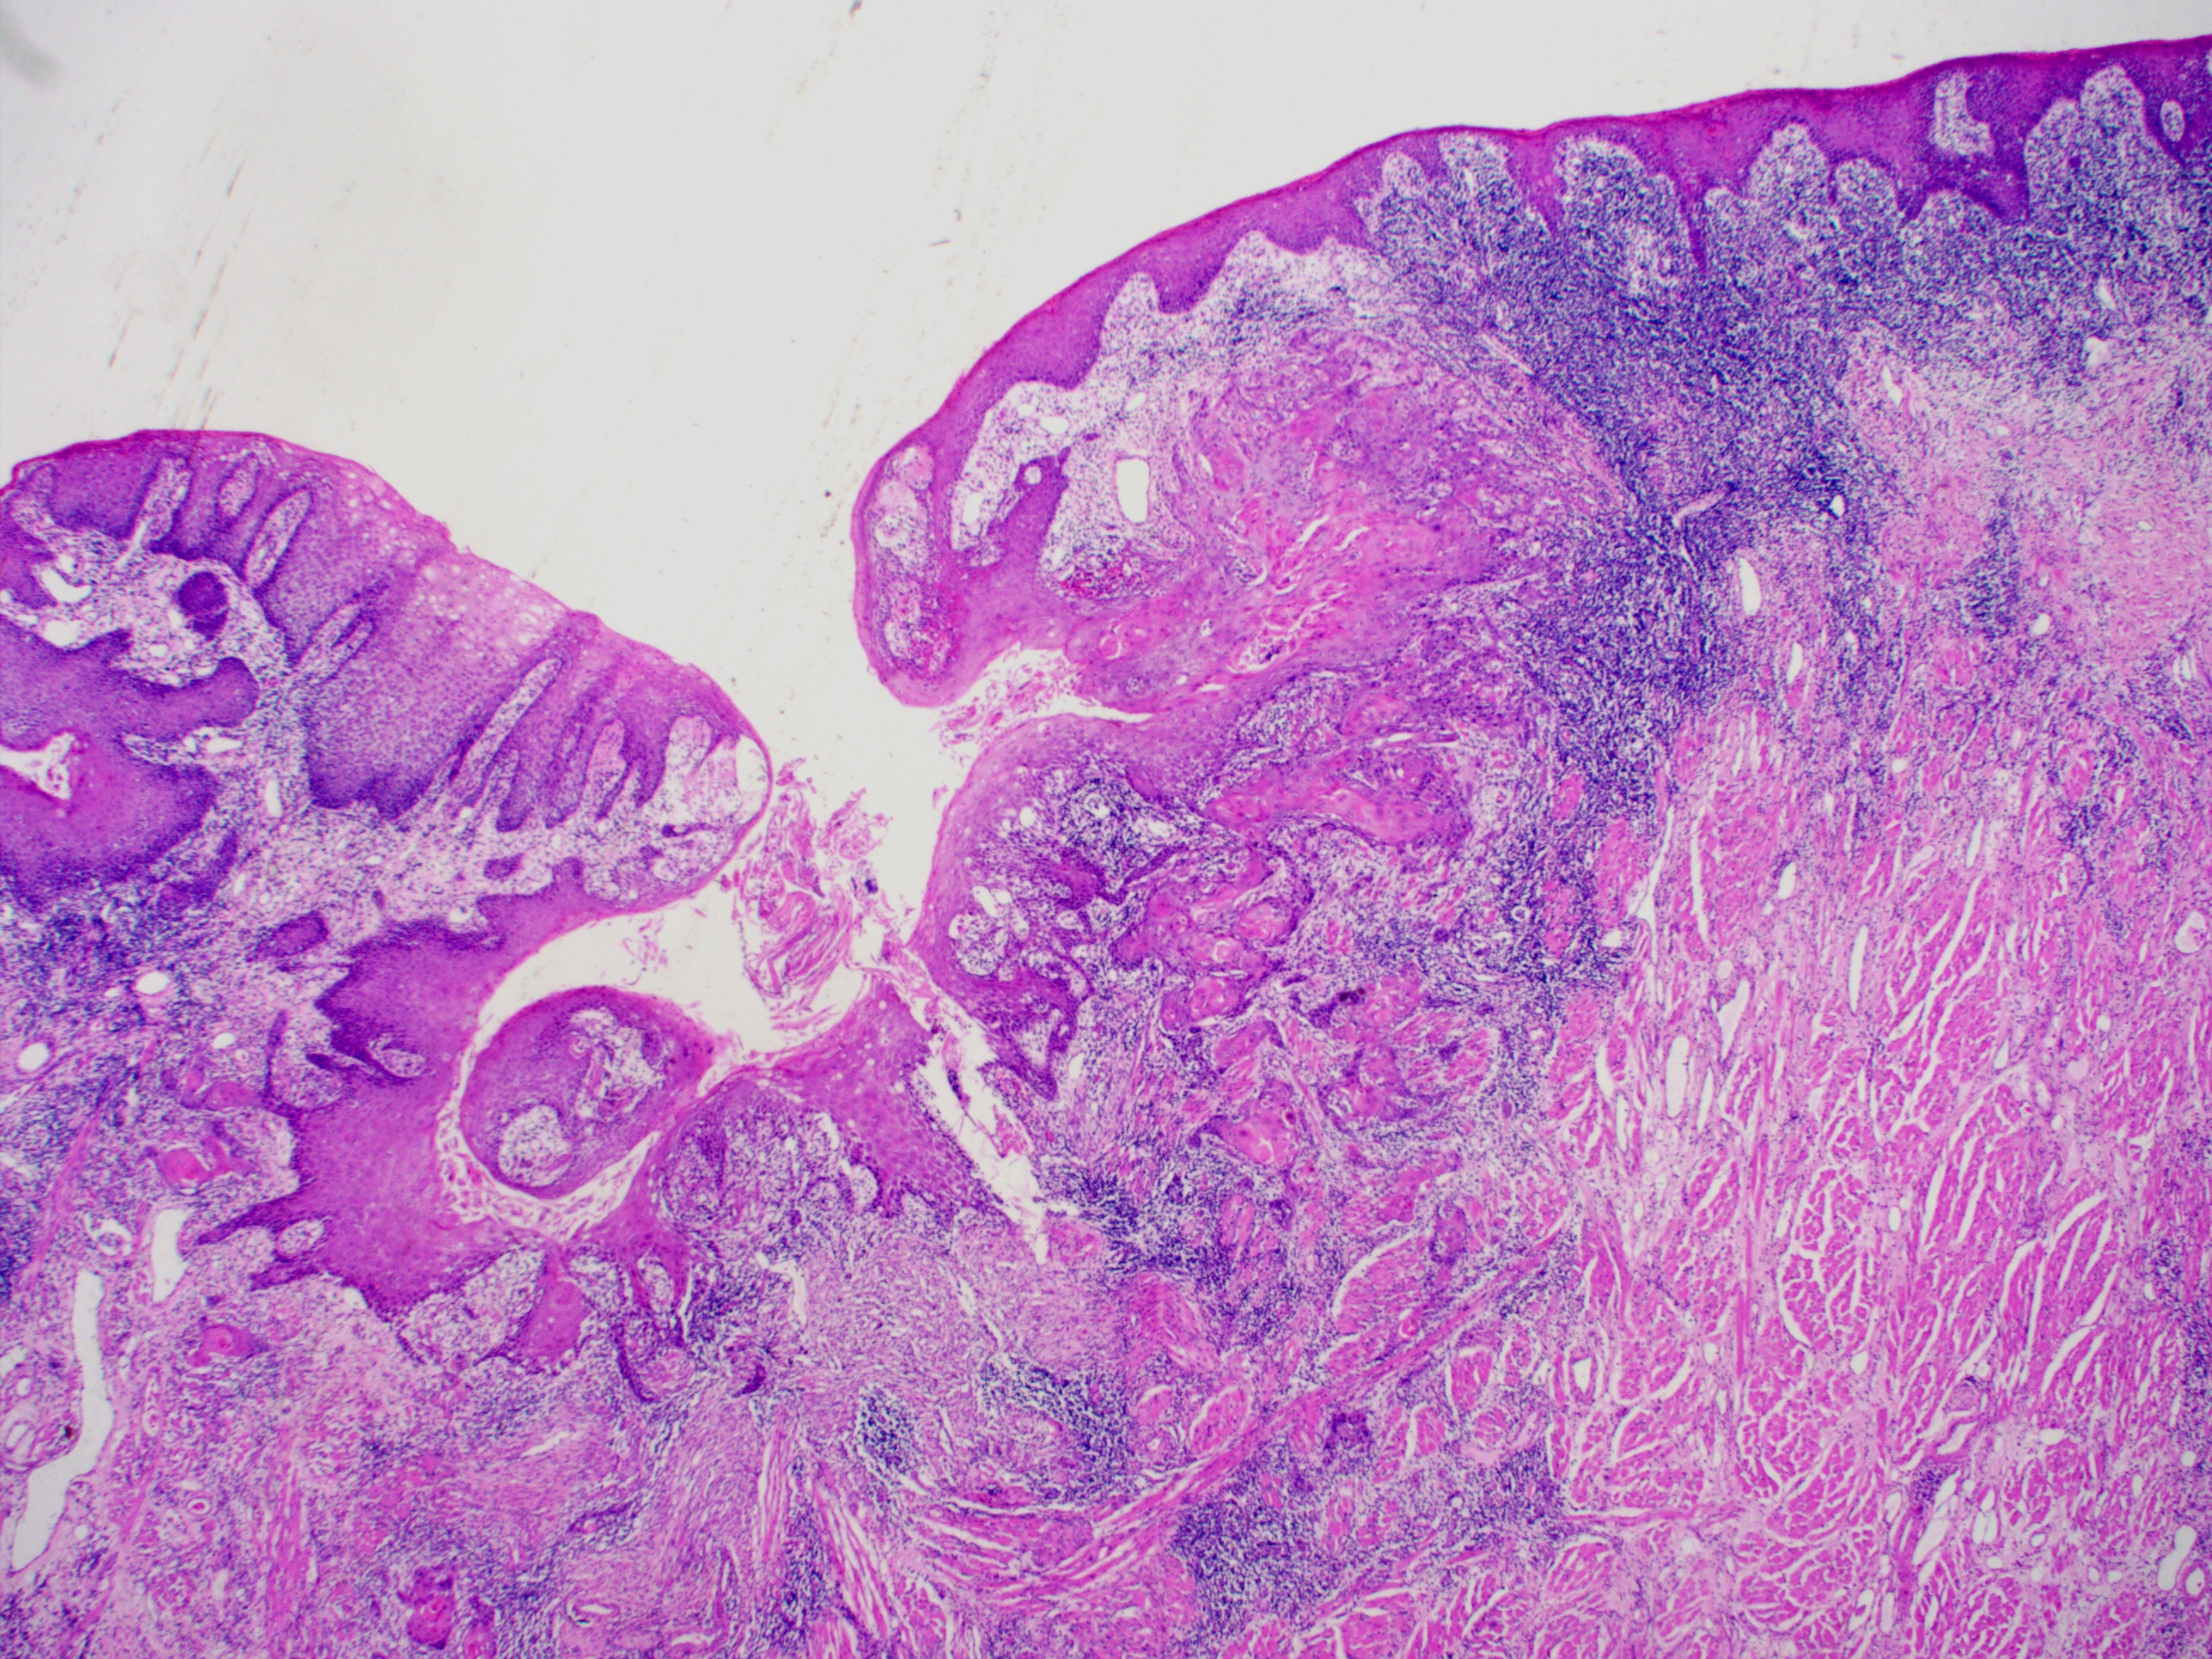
View 1: 2x objective.
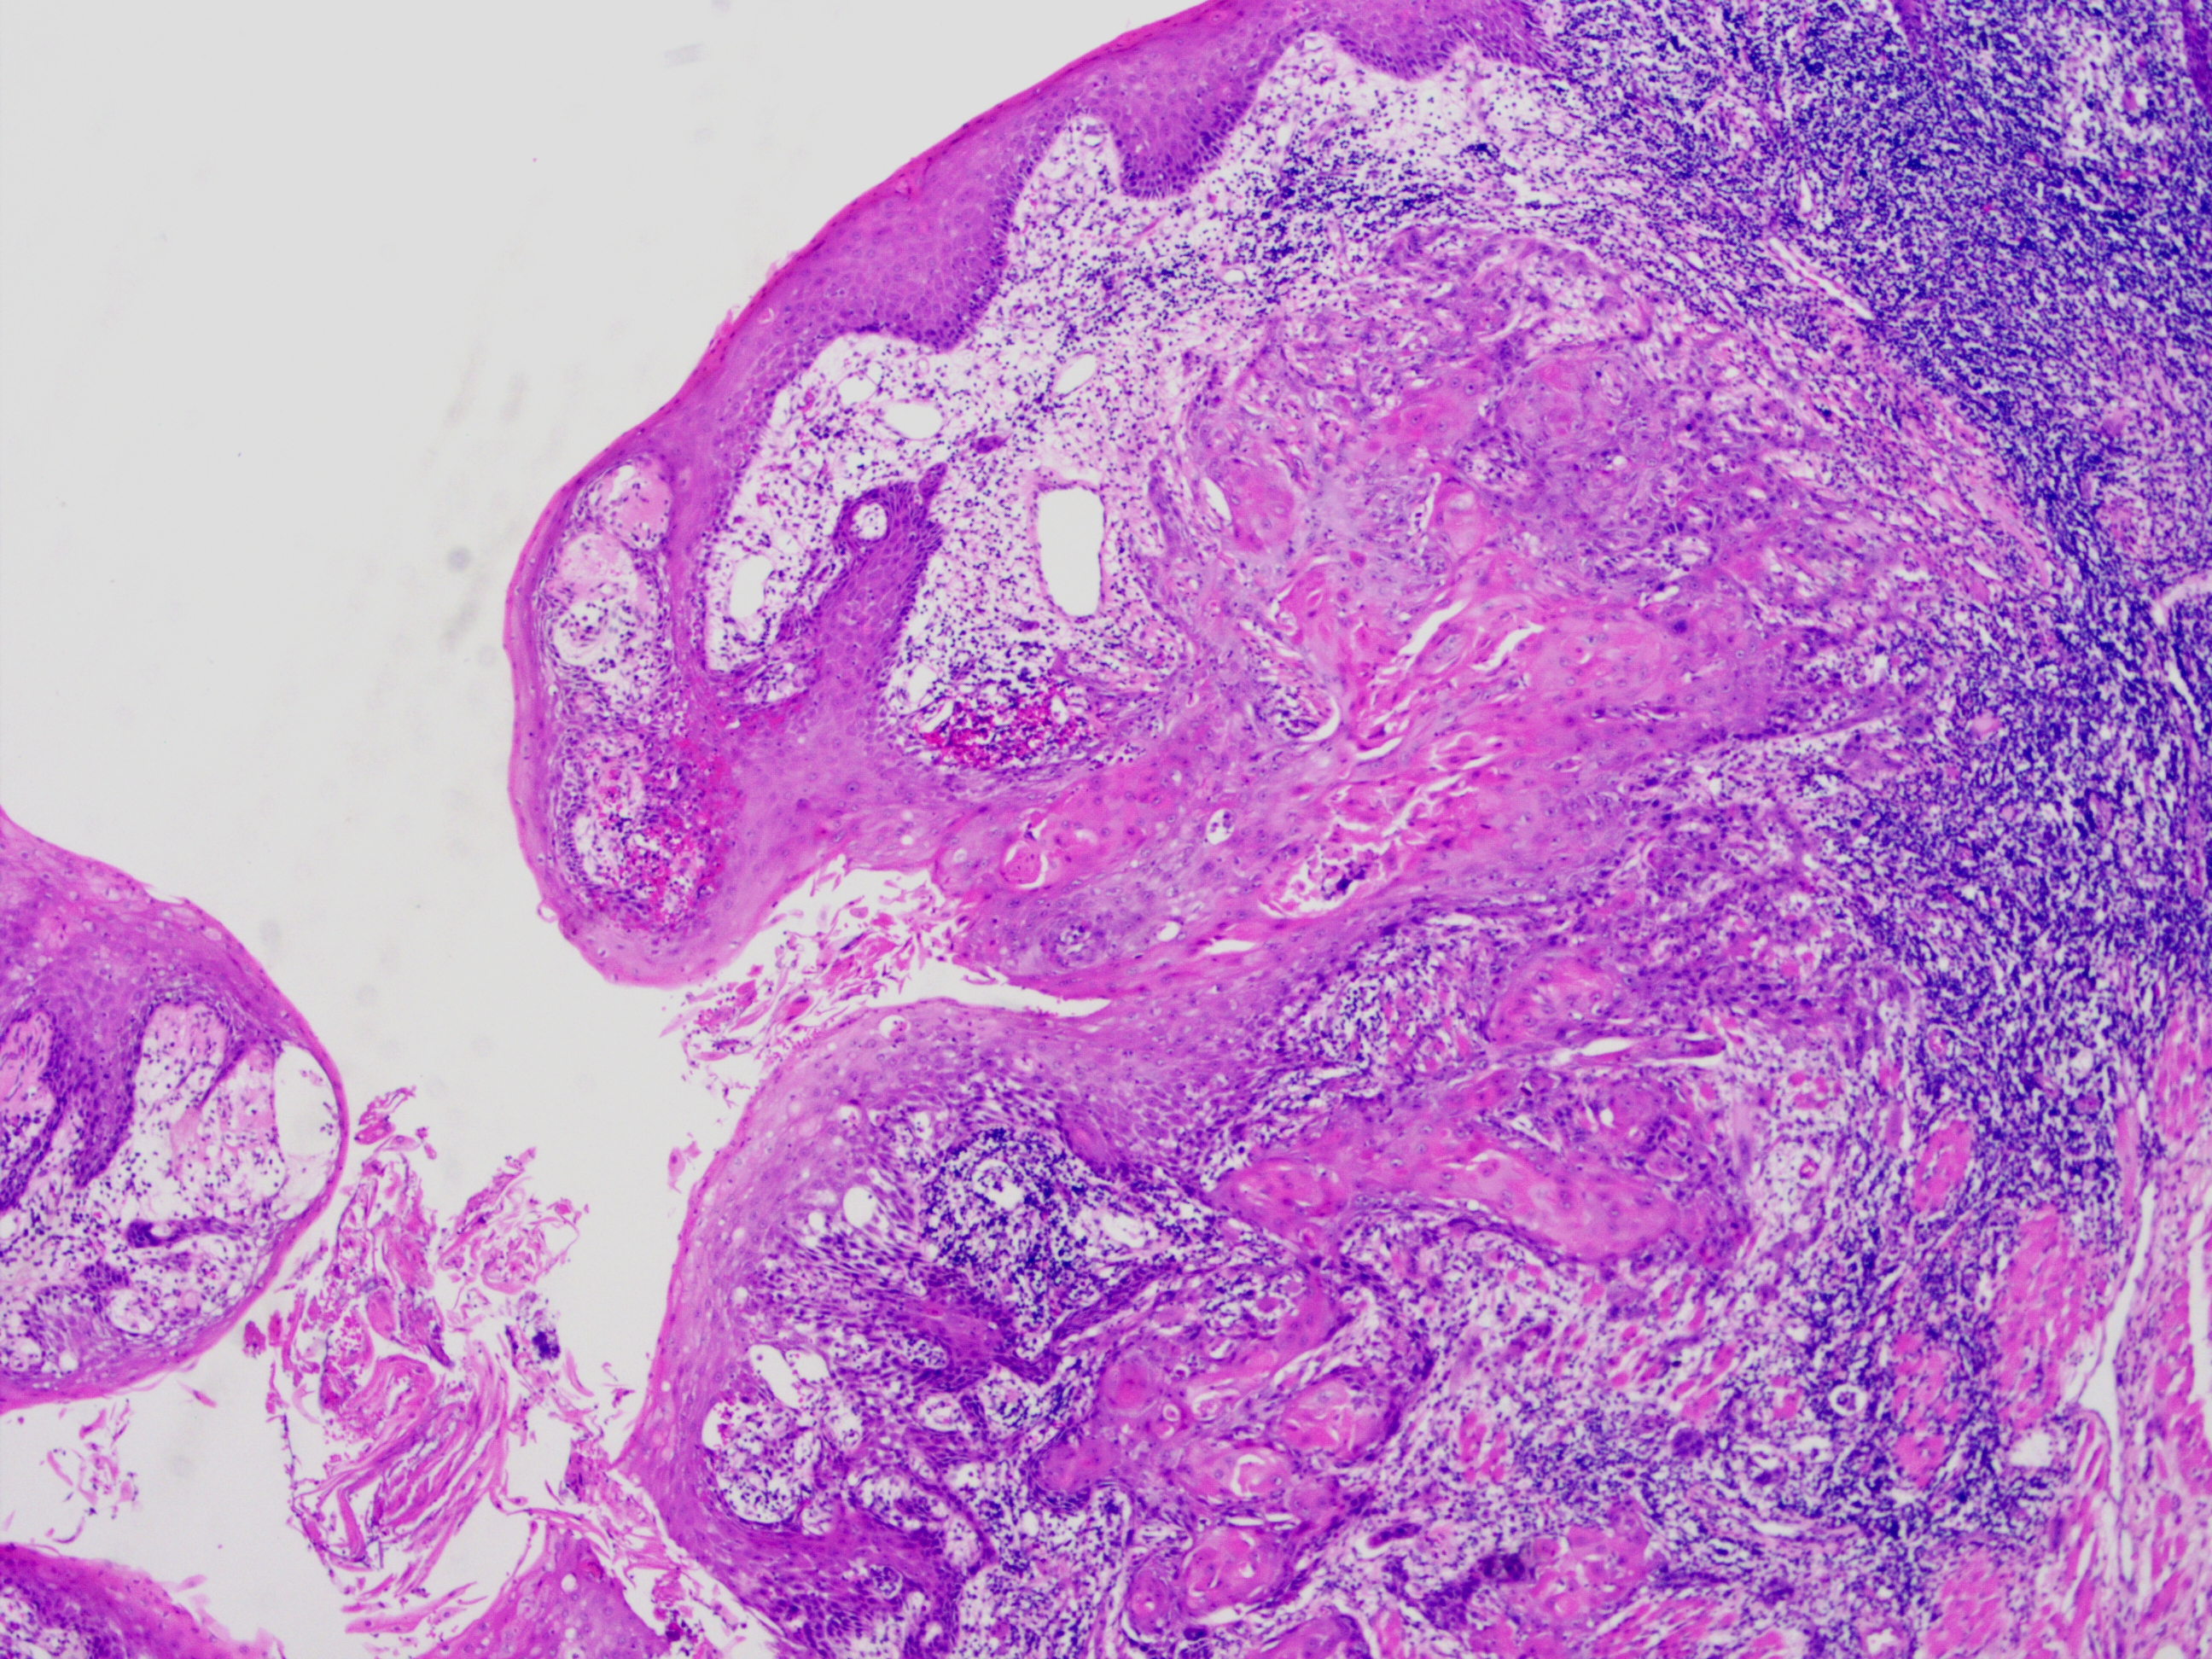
View 2: 4x objective.
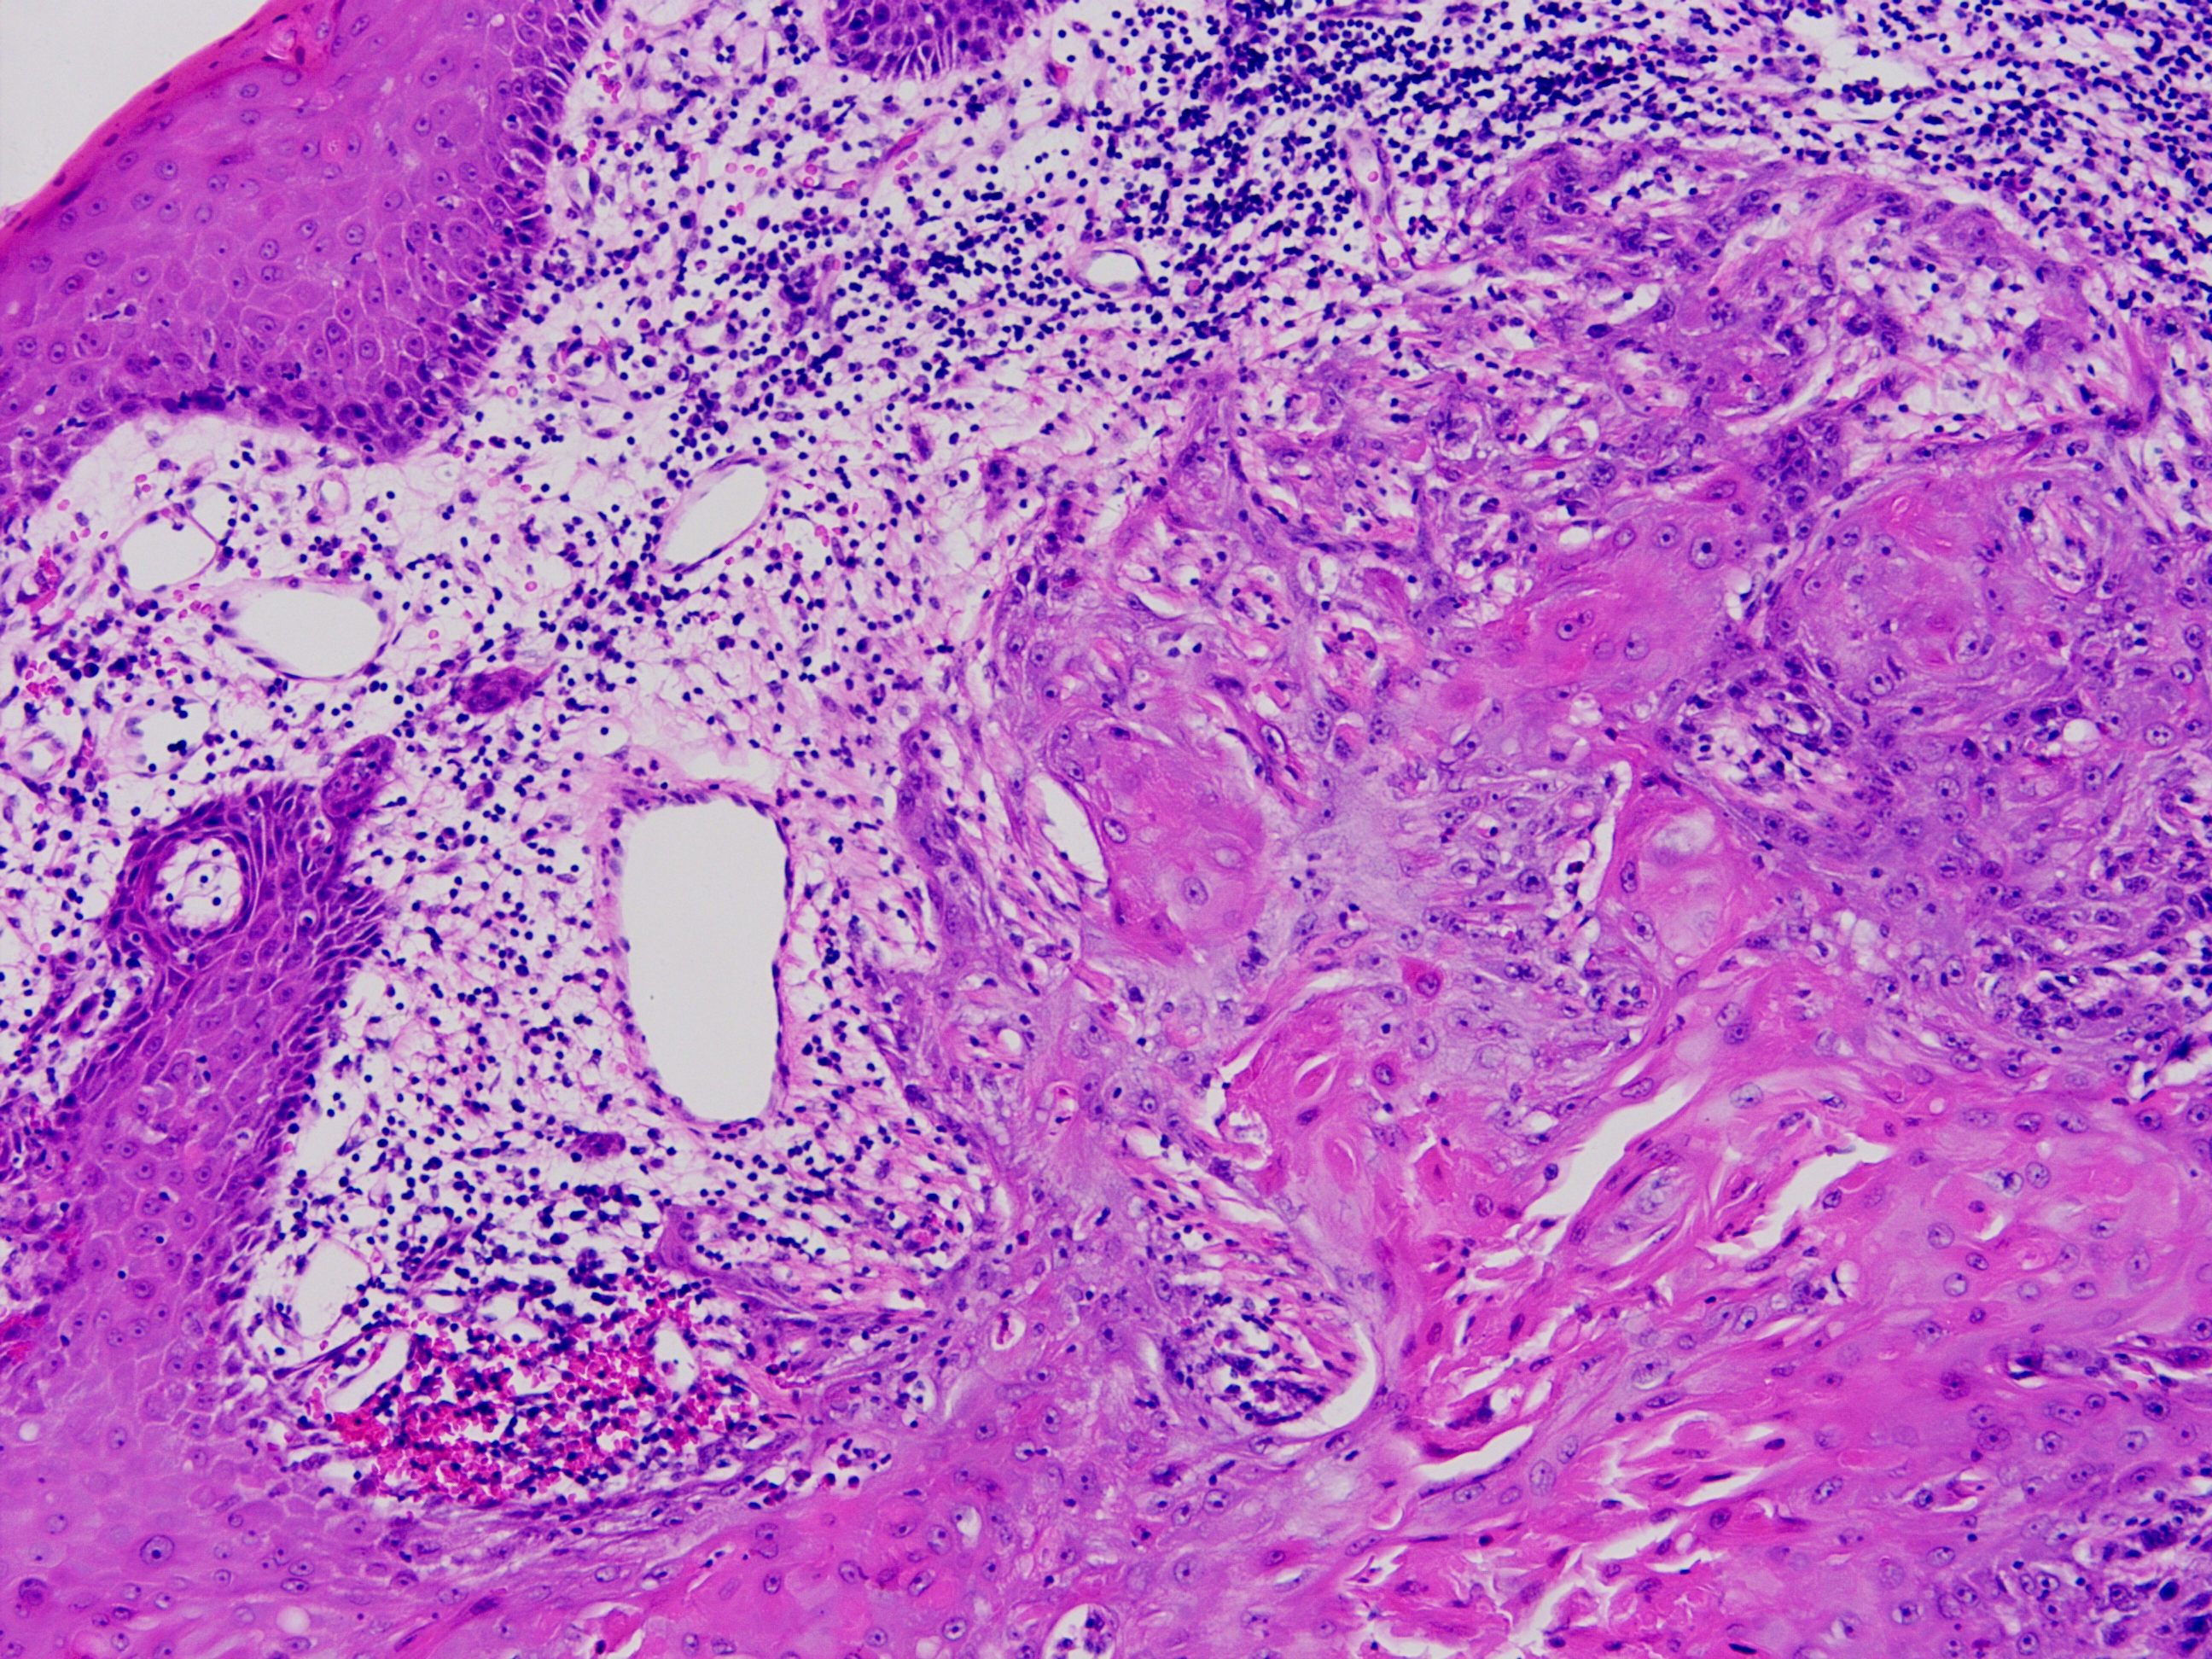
View 3: 10x objective.
Formalin-fixed, paraffin-embedded tissue from the tongue, stained with H&E; three views of one area from the lesion.
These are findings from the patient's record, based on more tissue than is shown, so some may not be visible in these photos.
{"diagnosis": "oral squamous cell carcinoma", "differentiation": "moderately differentiated", "recorded_in_chart": {"vascular_invasion": false, "perineural_invasion": true, "lymph_node_metastasis": false, "resection_margin": "negative"}}